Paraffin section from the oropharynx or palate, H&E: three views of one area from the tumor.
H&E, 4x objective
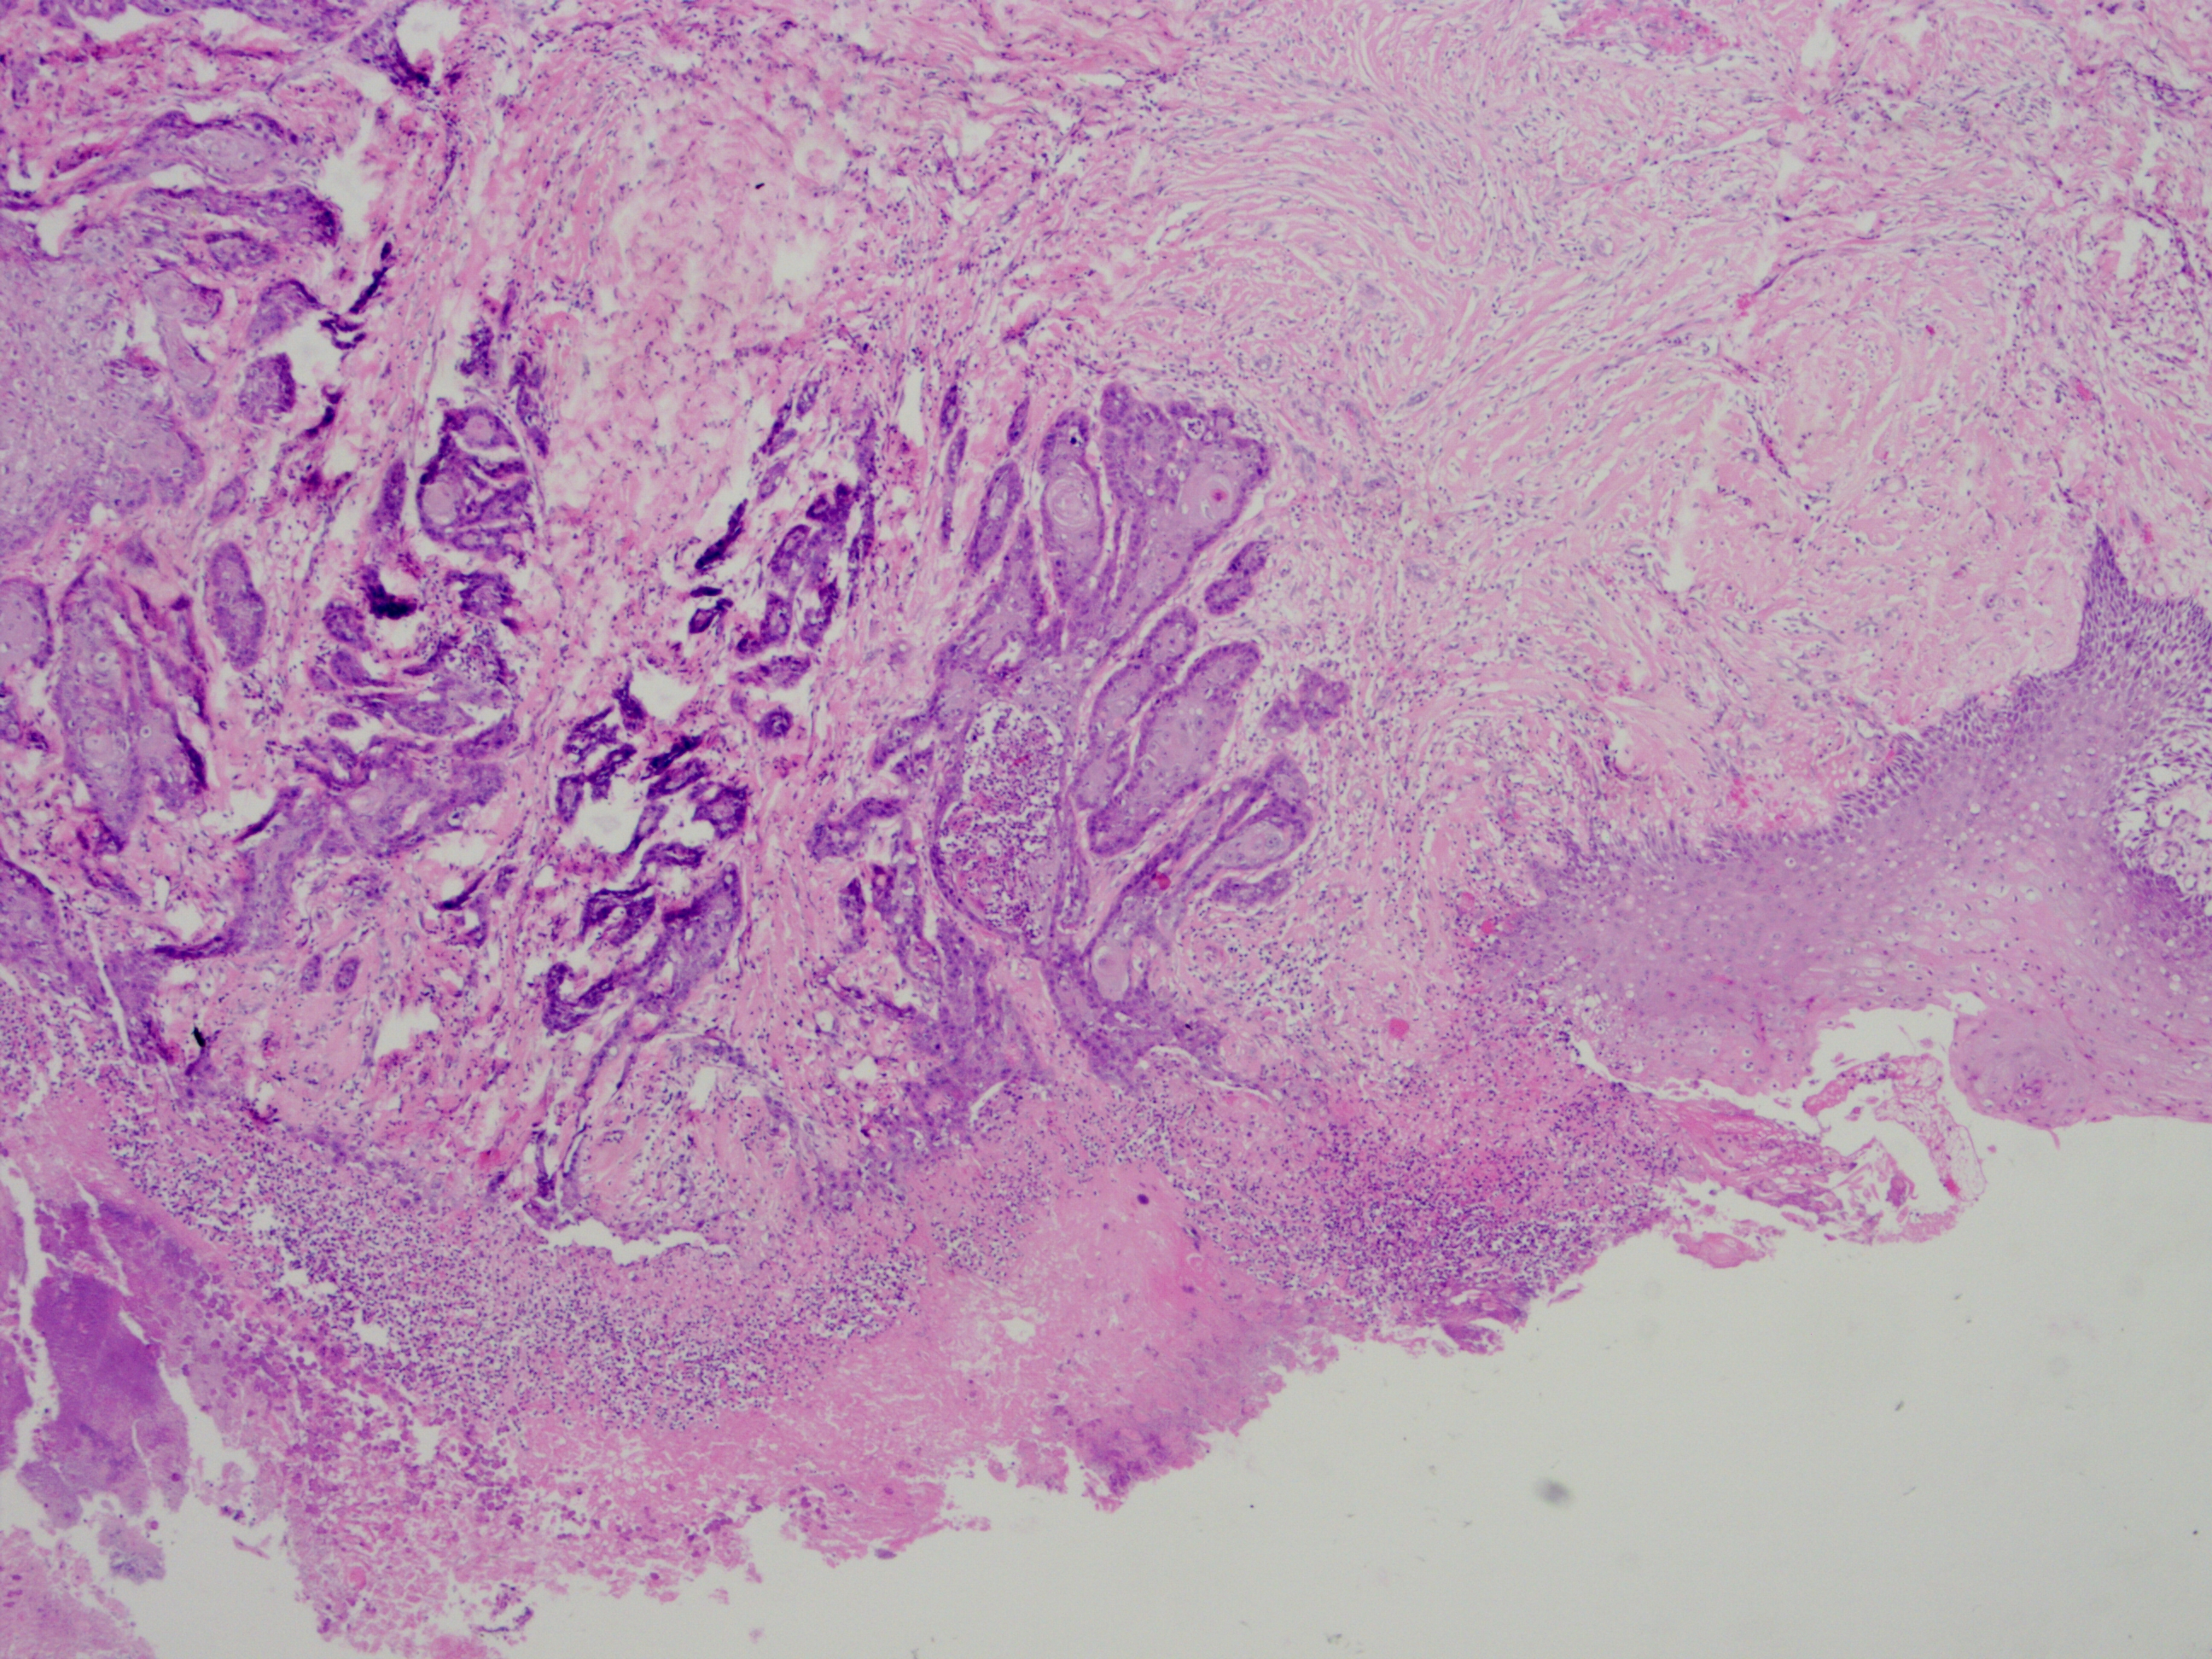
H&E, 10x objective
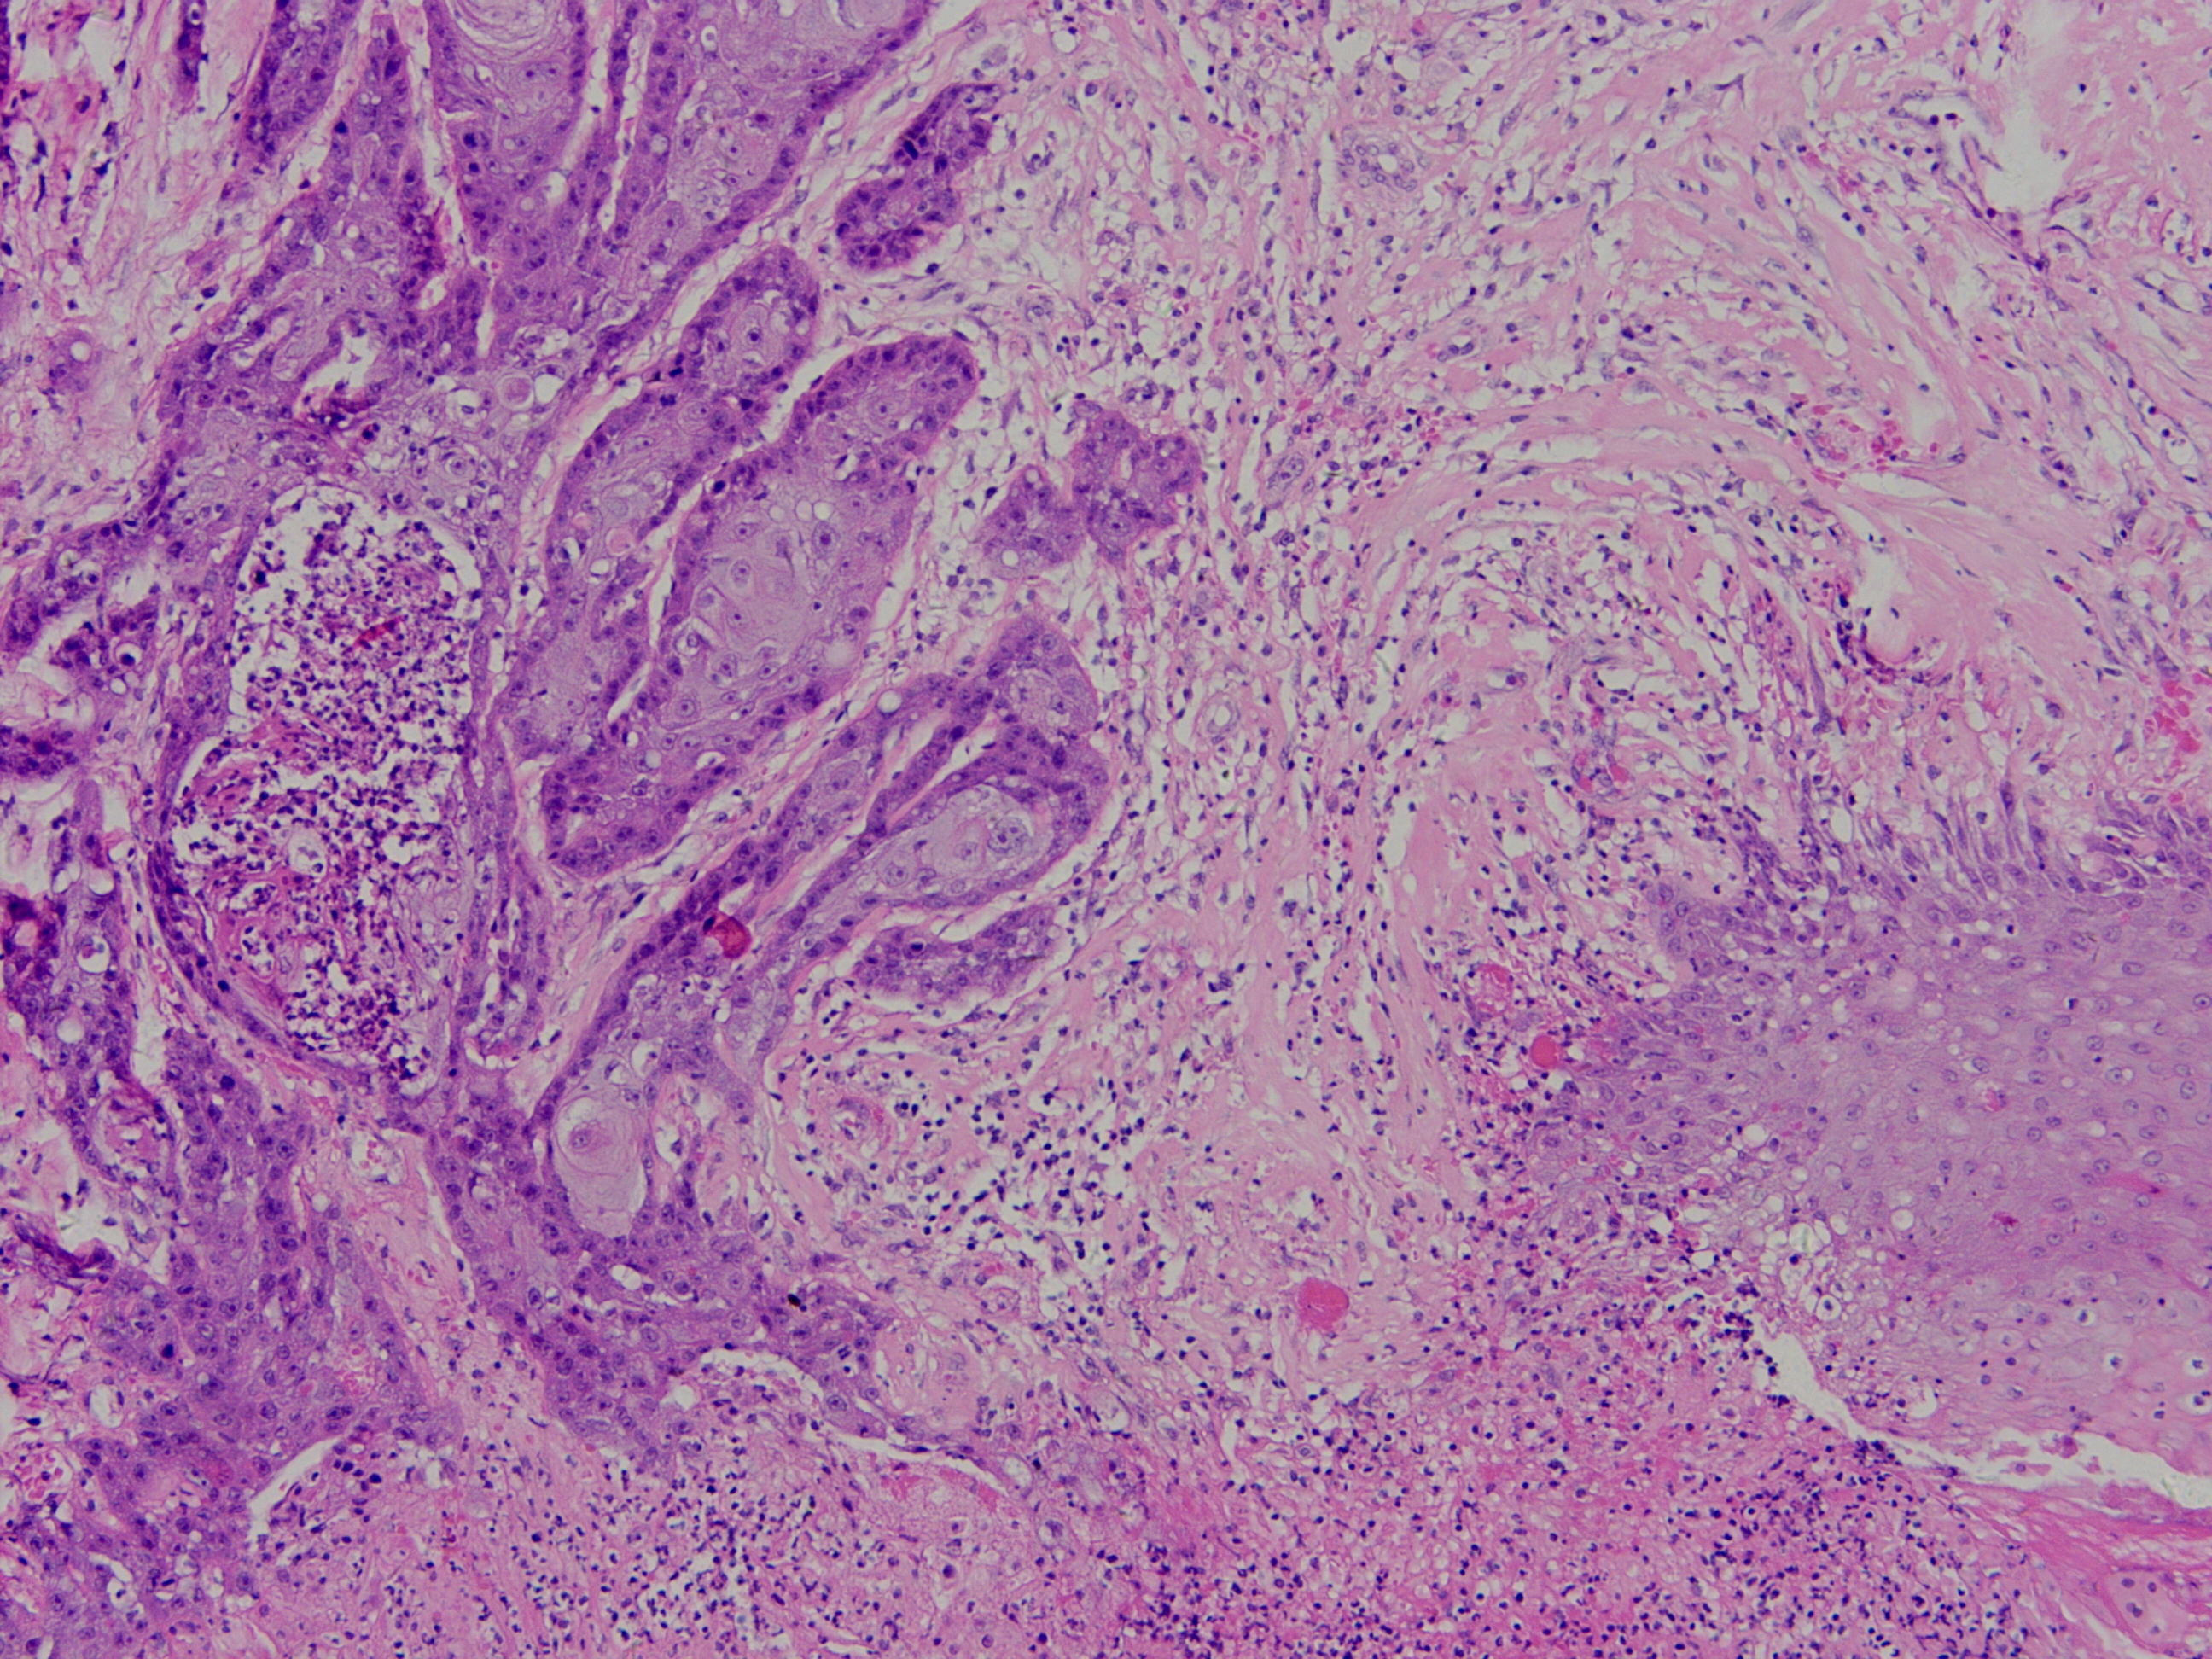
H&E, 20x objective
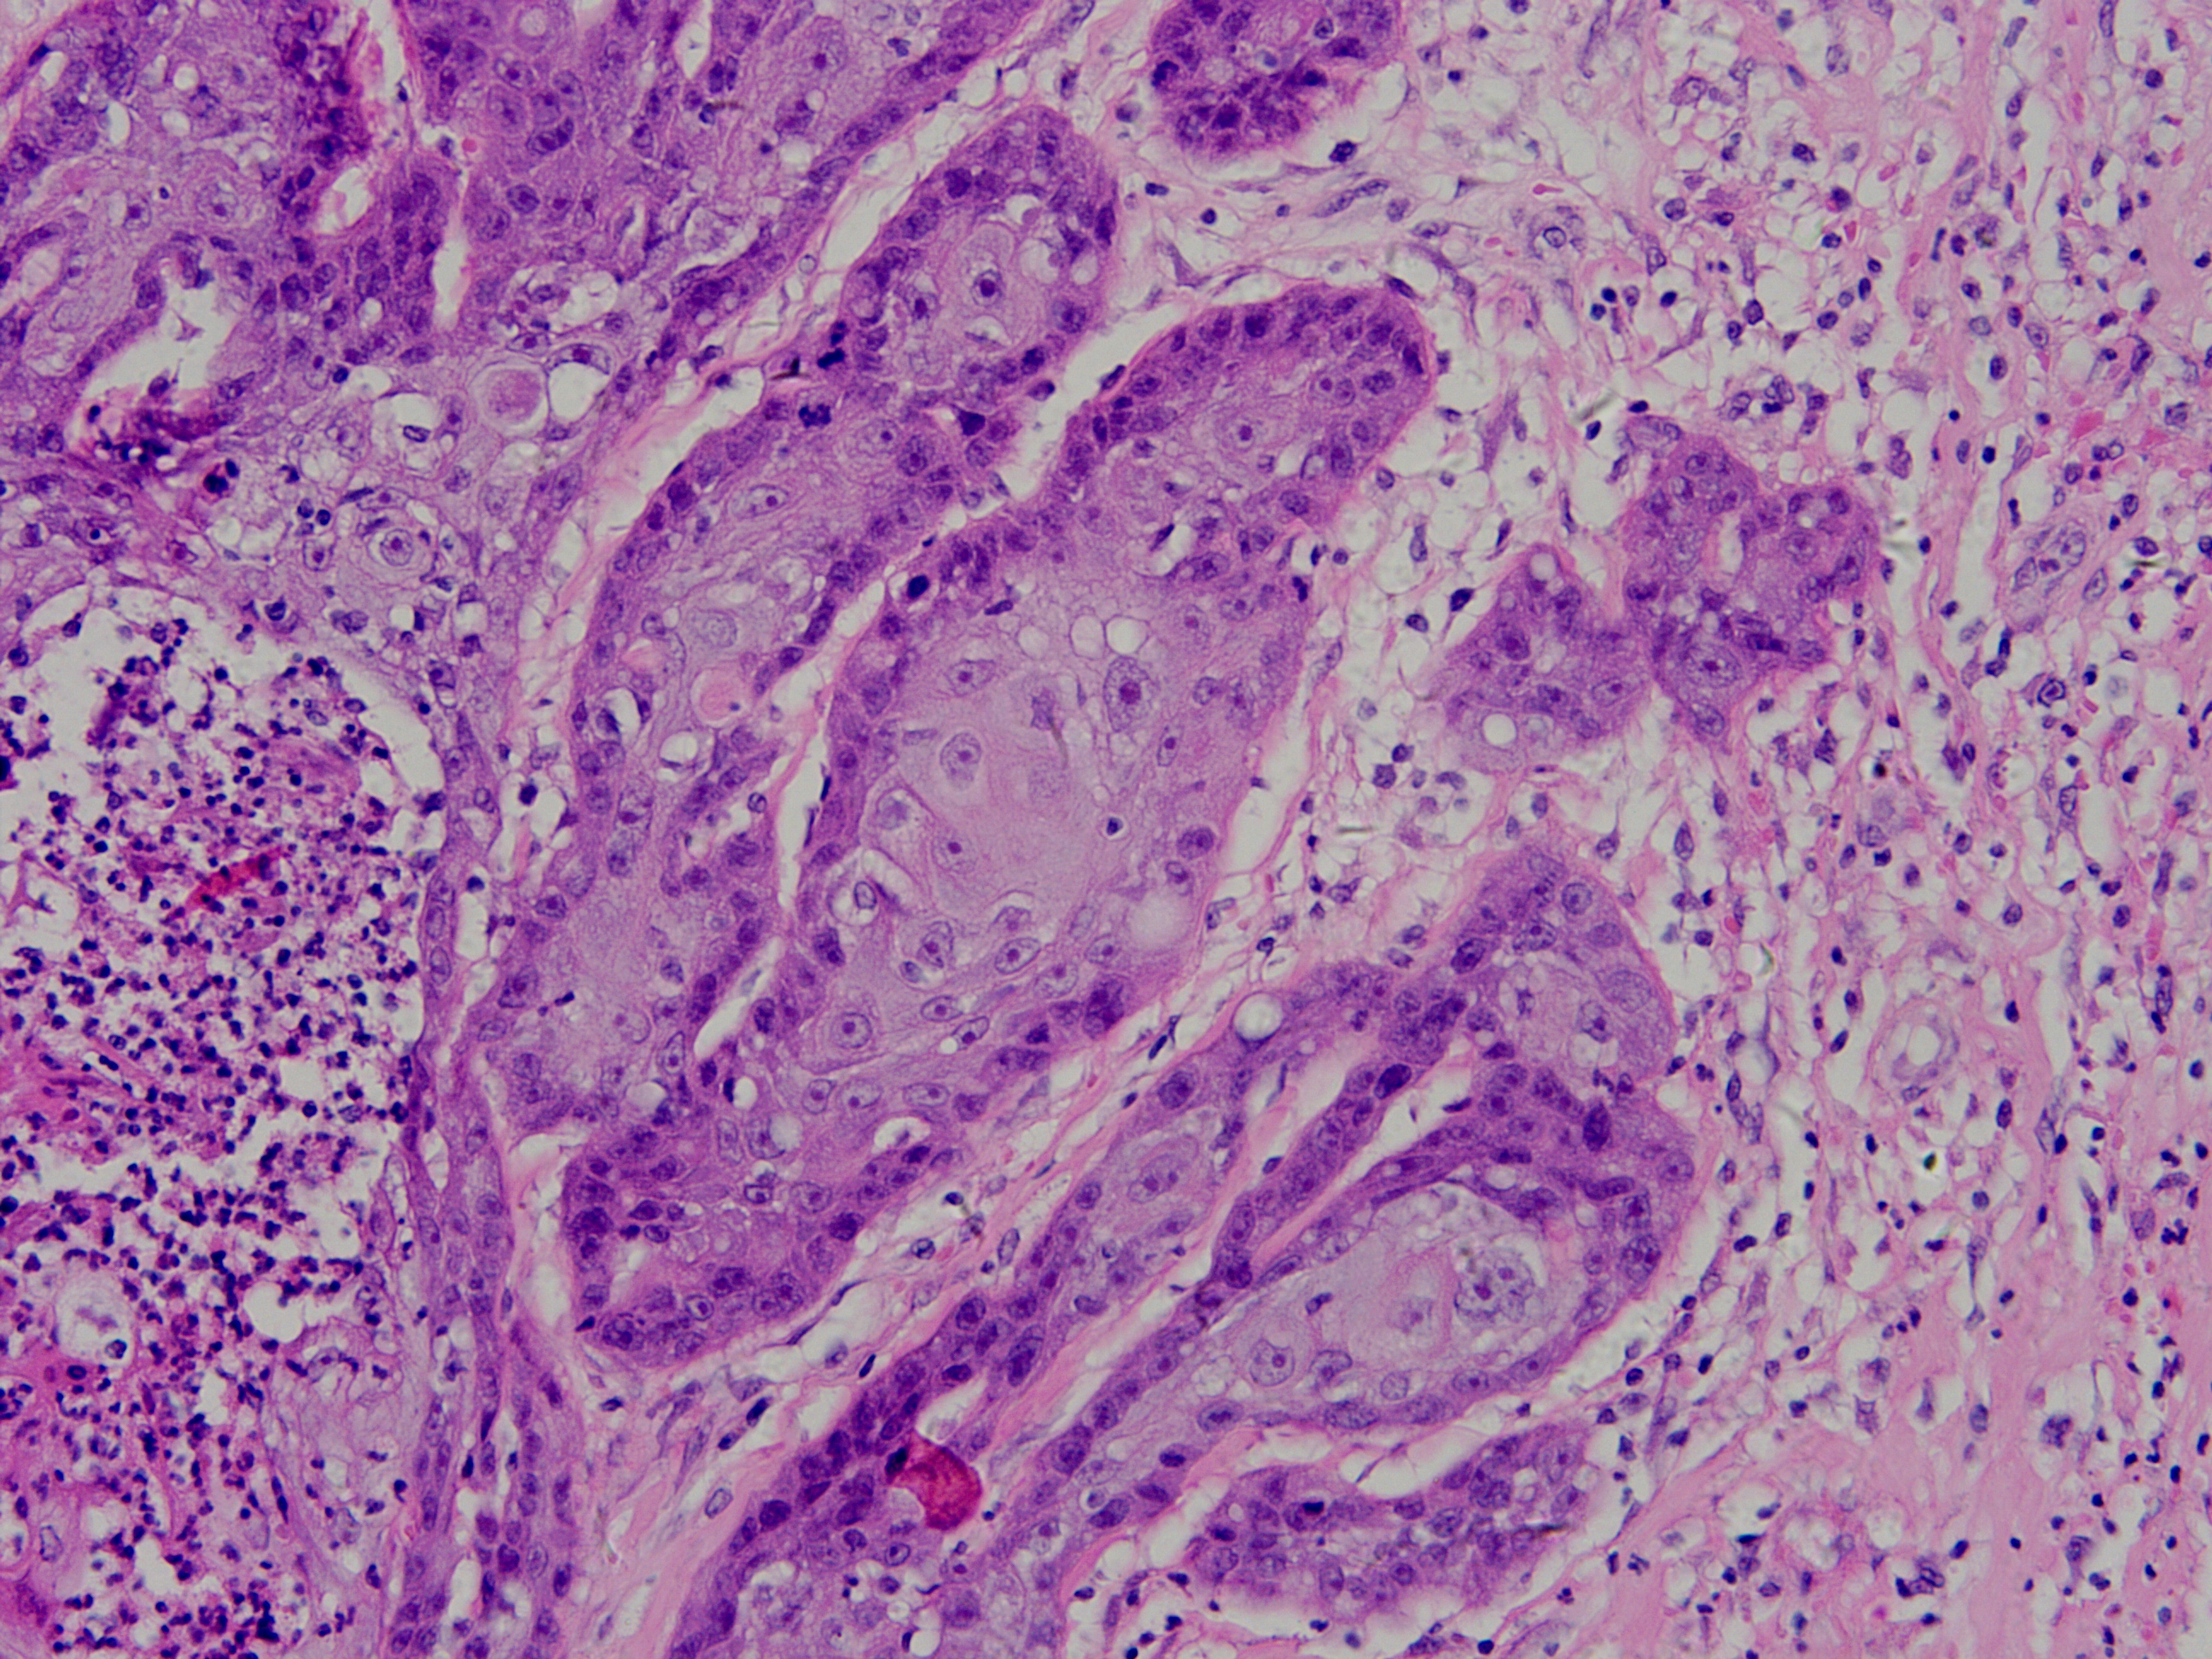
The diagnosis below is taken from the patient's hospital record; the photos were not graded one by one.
The tumor was diagnosed as moderately differentiated squamous cell carcinoma (G2).